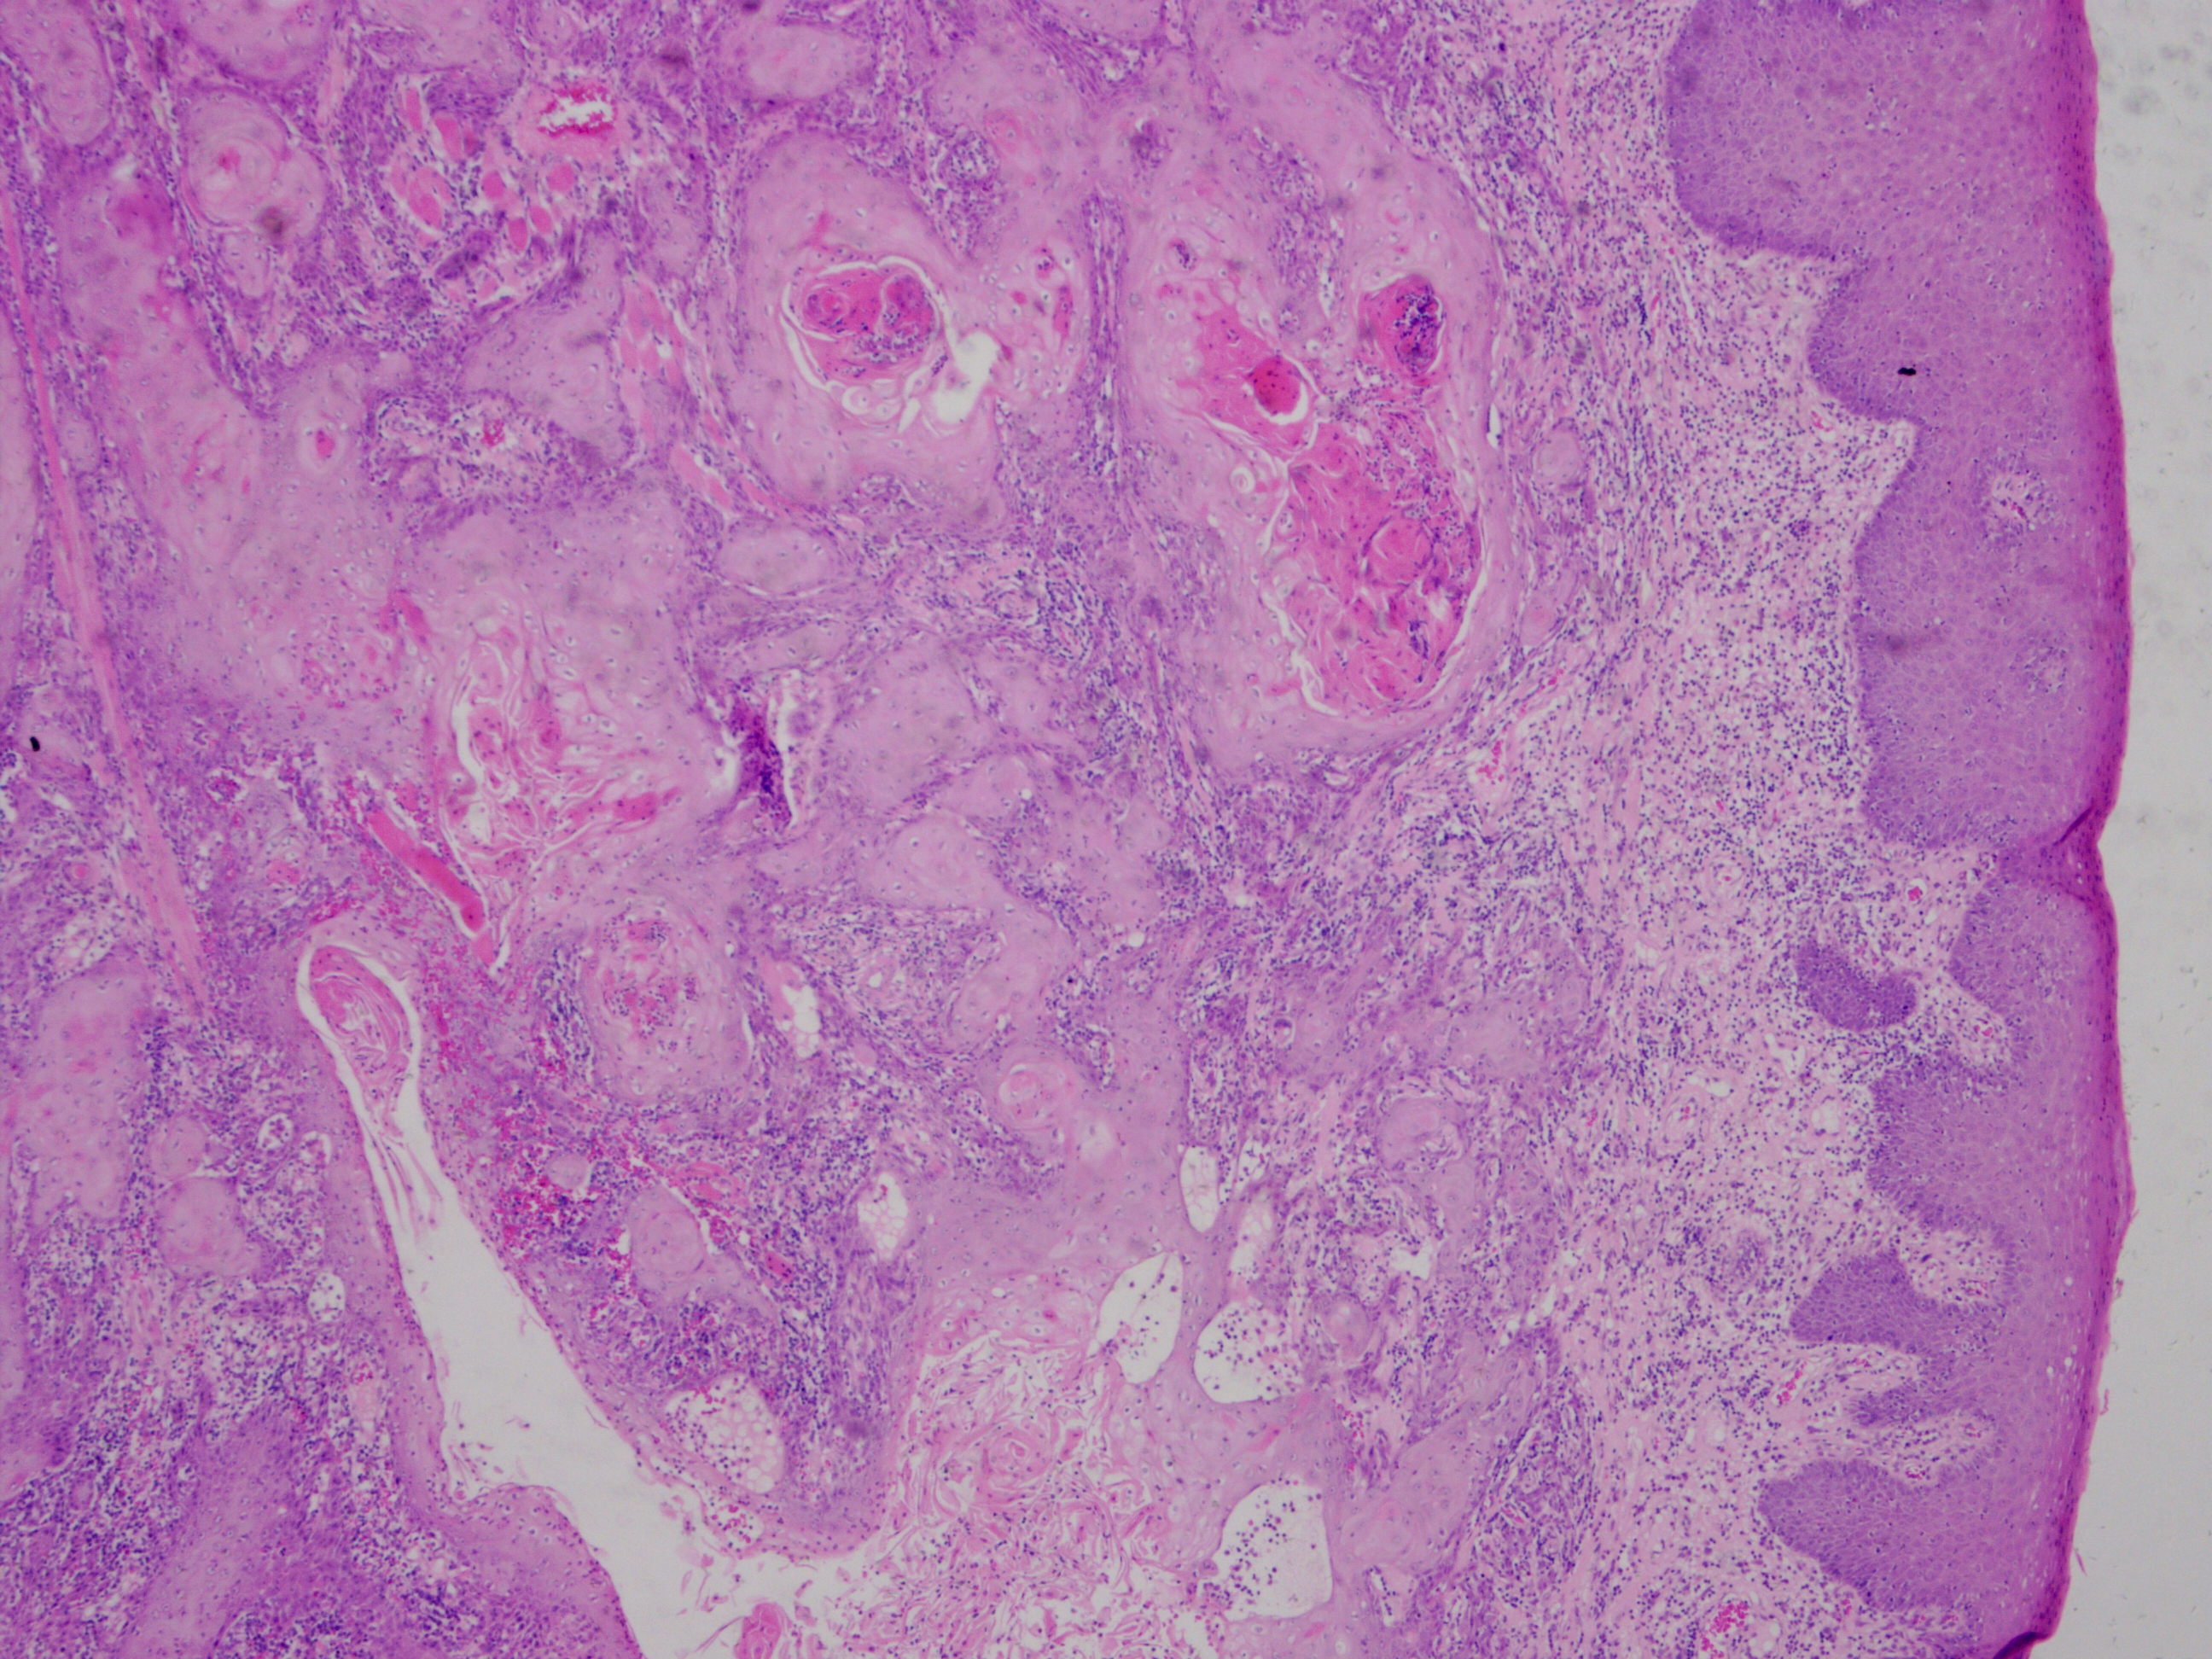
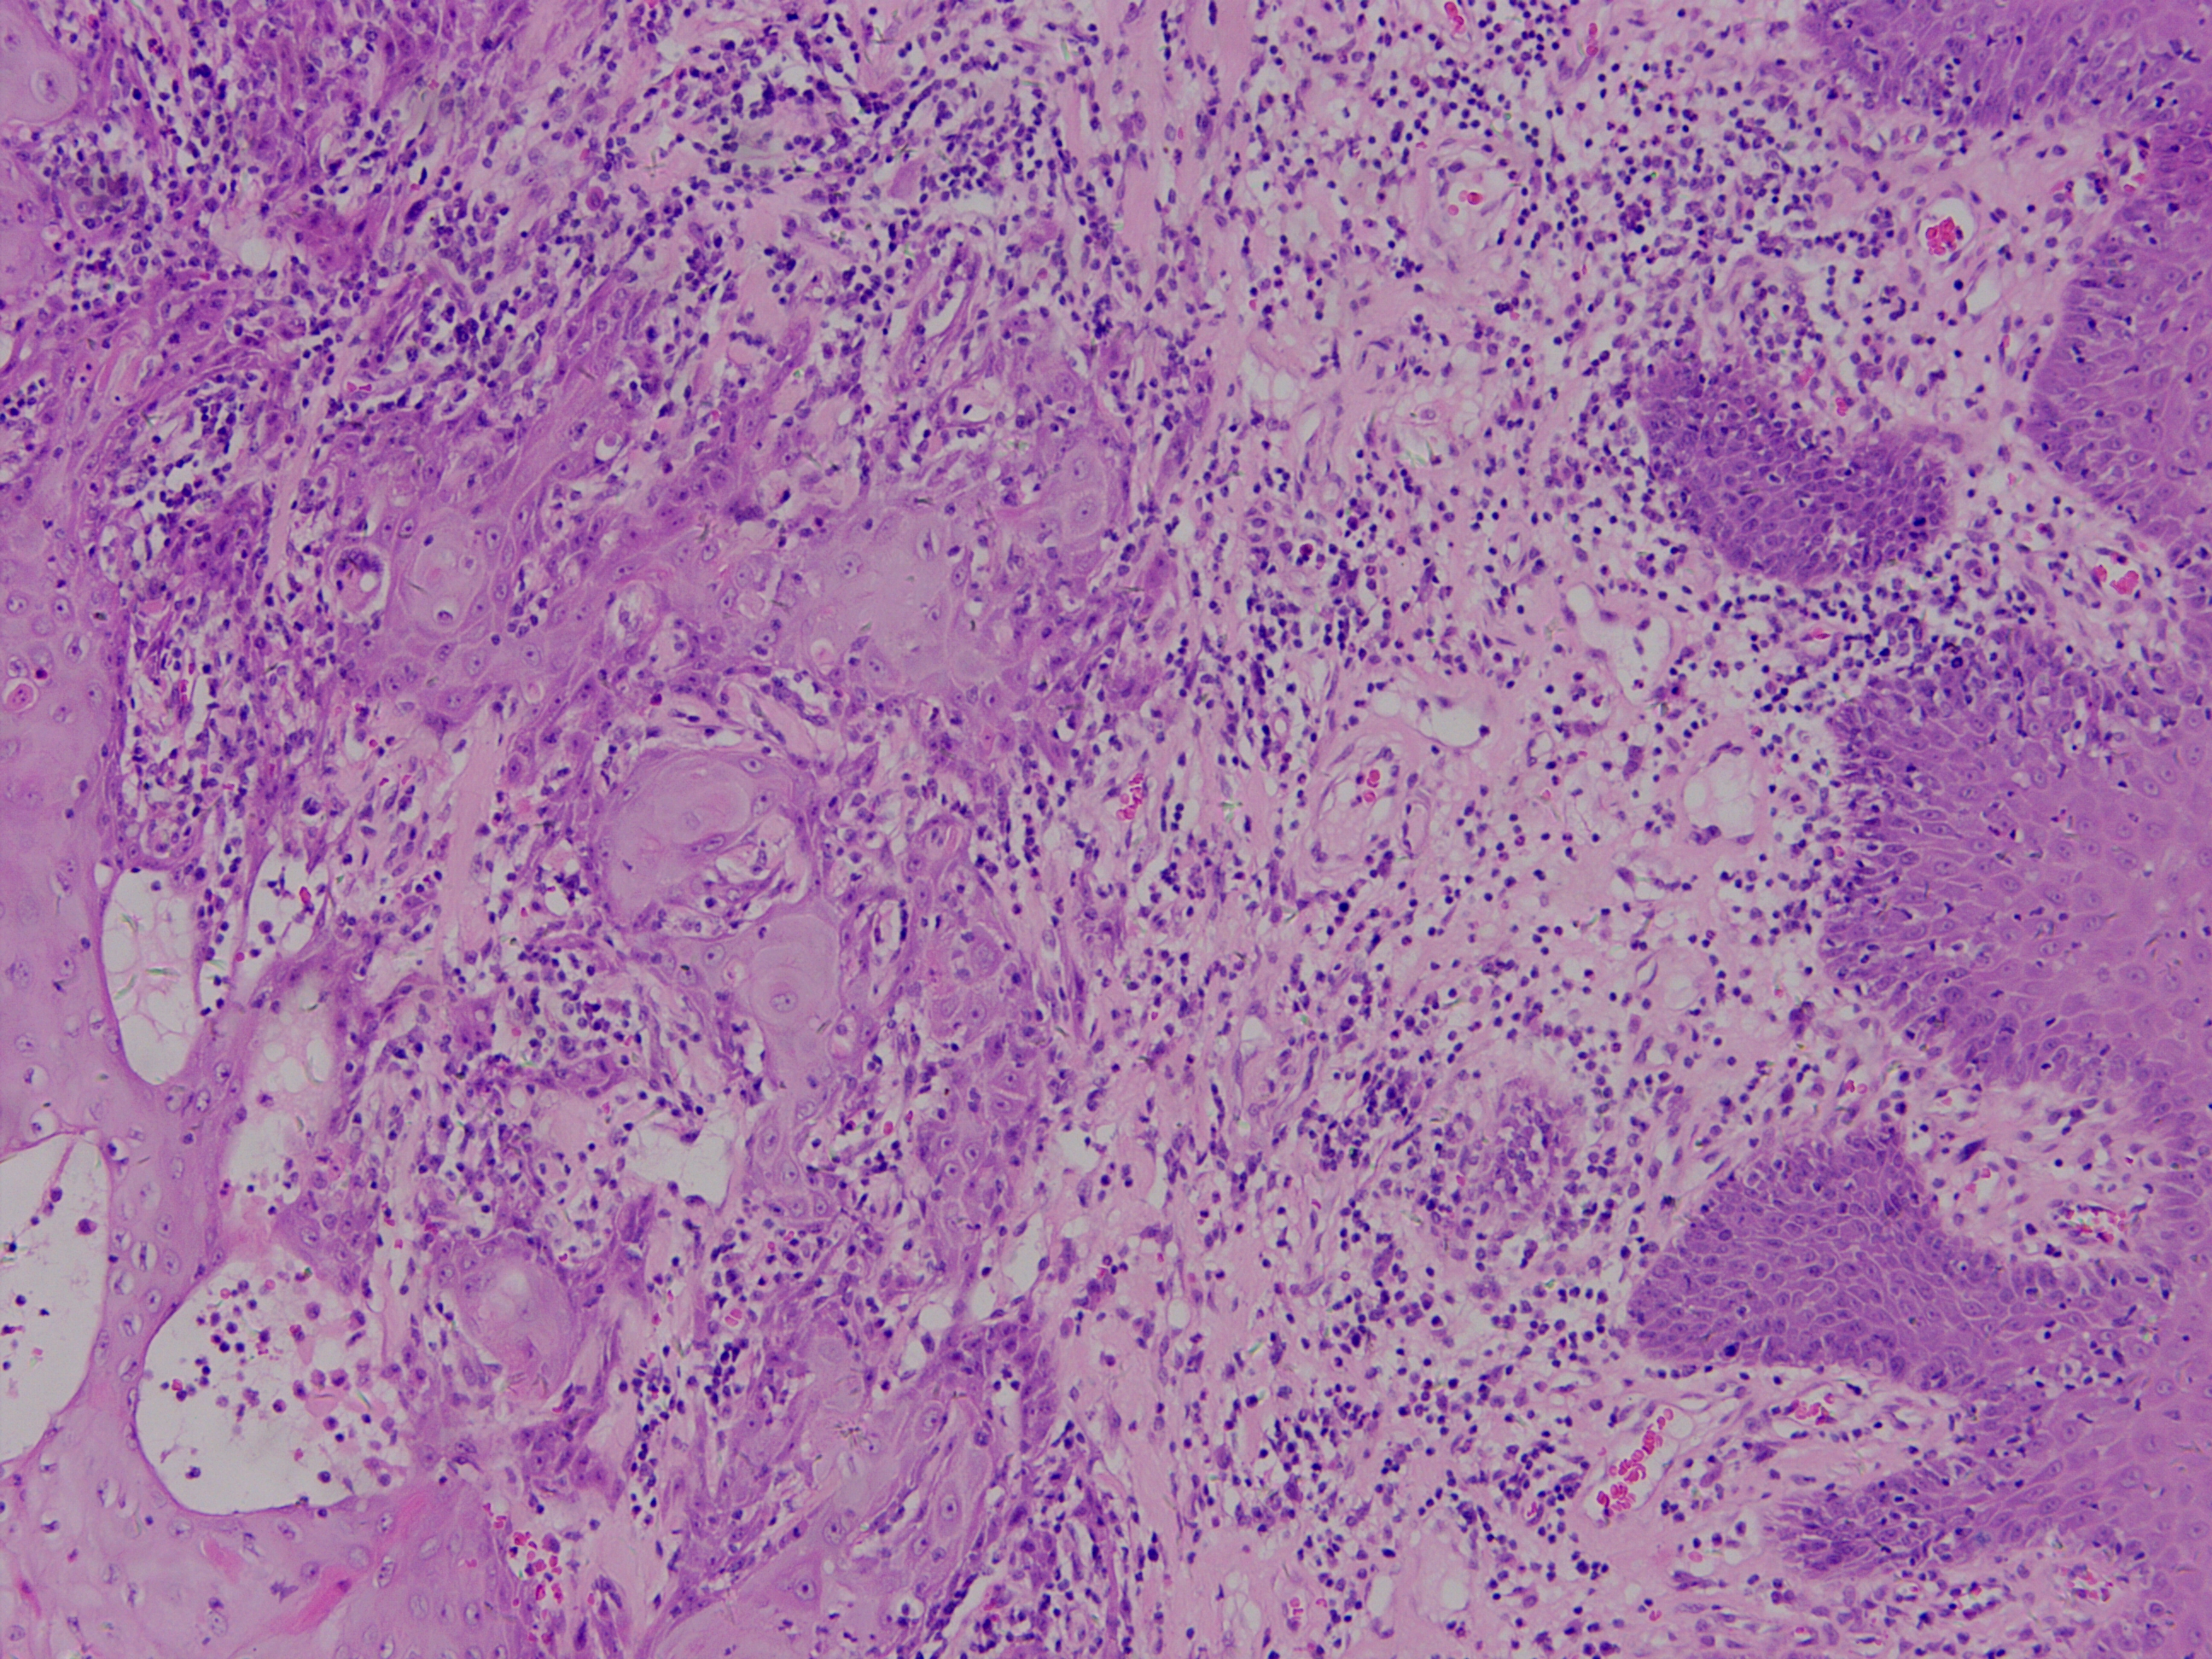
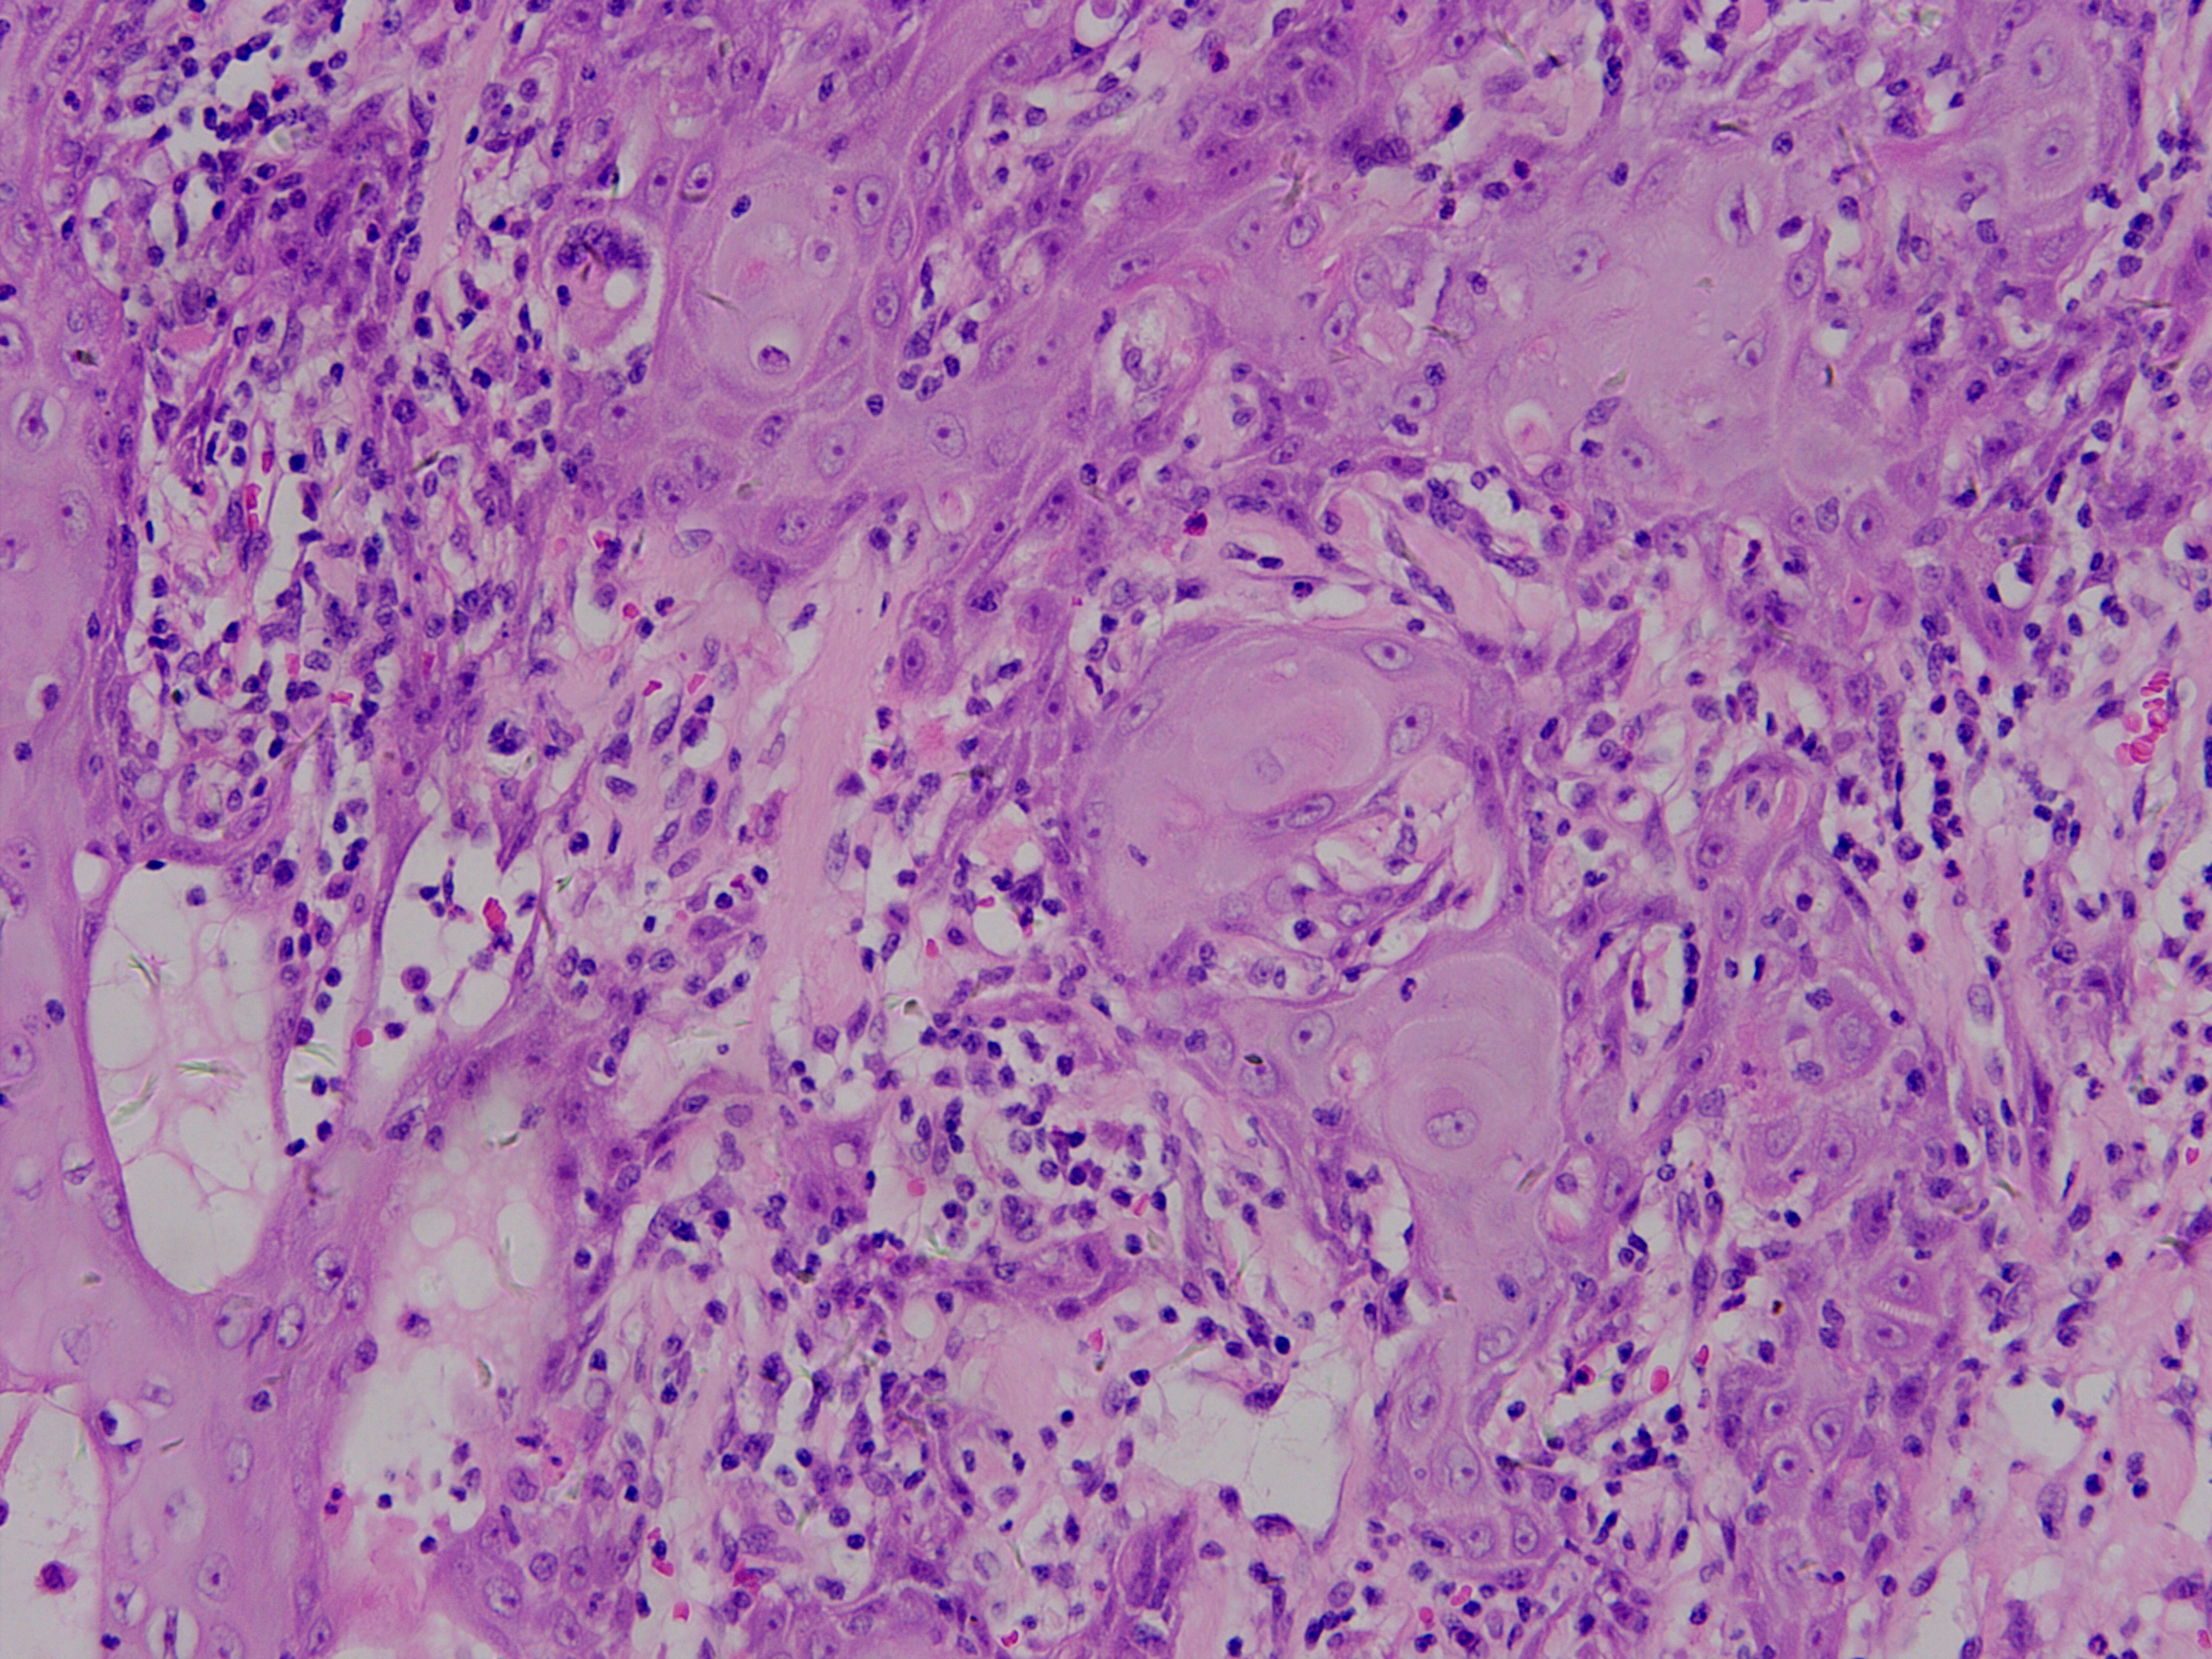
Three views of one area with objectives of 4×, 10× and 20×, in that order: a lesion removed from the tongue, stained with H&E, showing the tumor.
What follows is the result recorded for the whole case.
Pathology gave a diagnosis of squamous cell carcinoma (SCC), well differentiated.